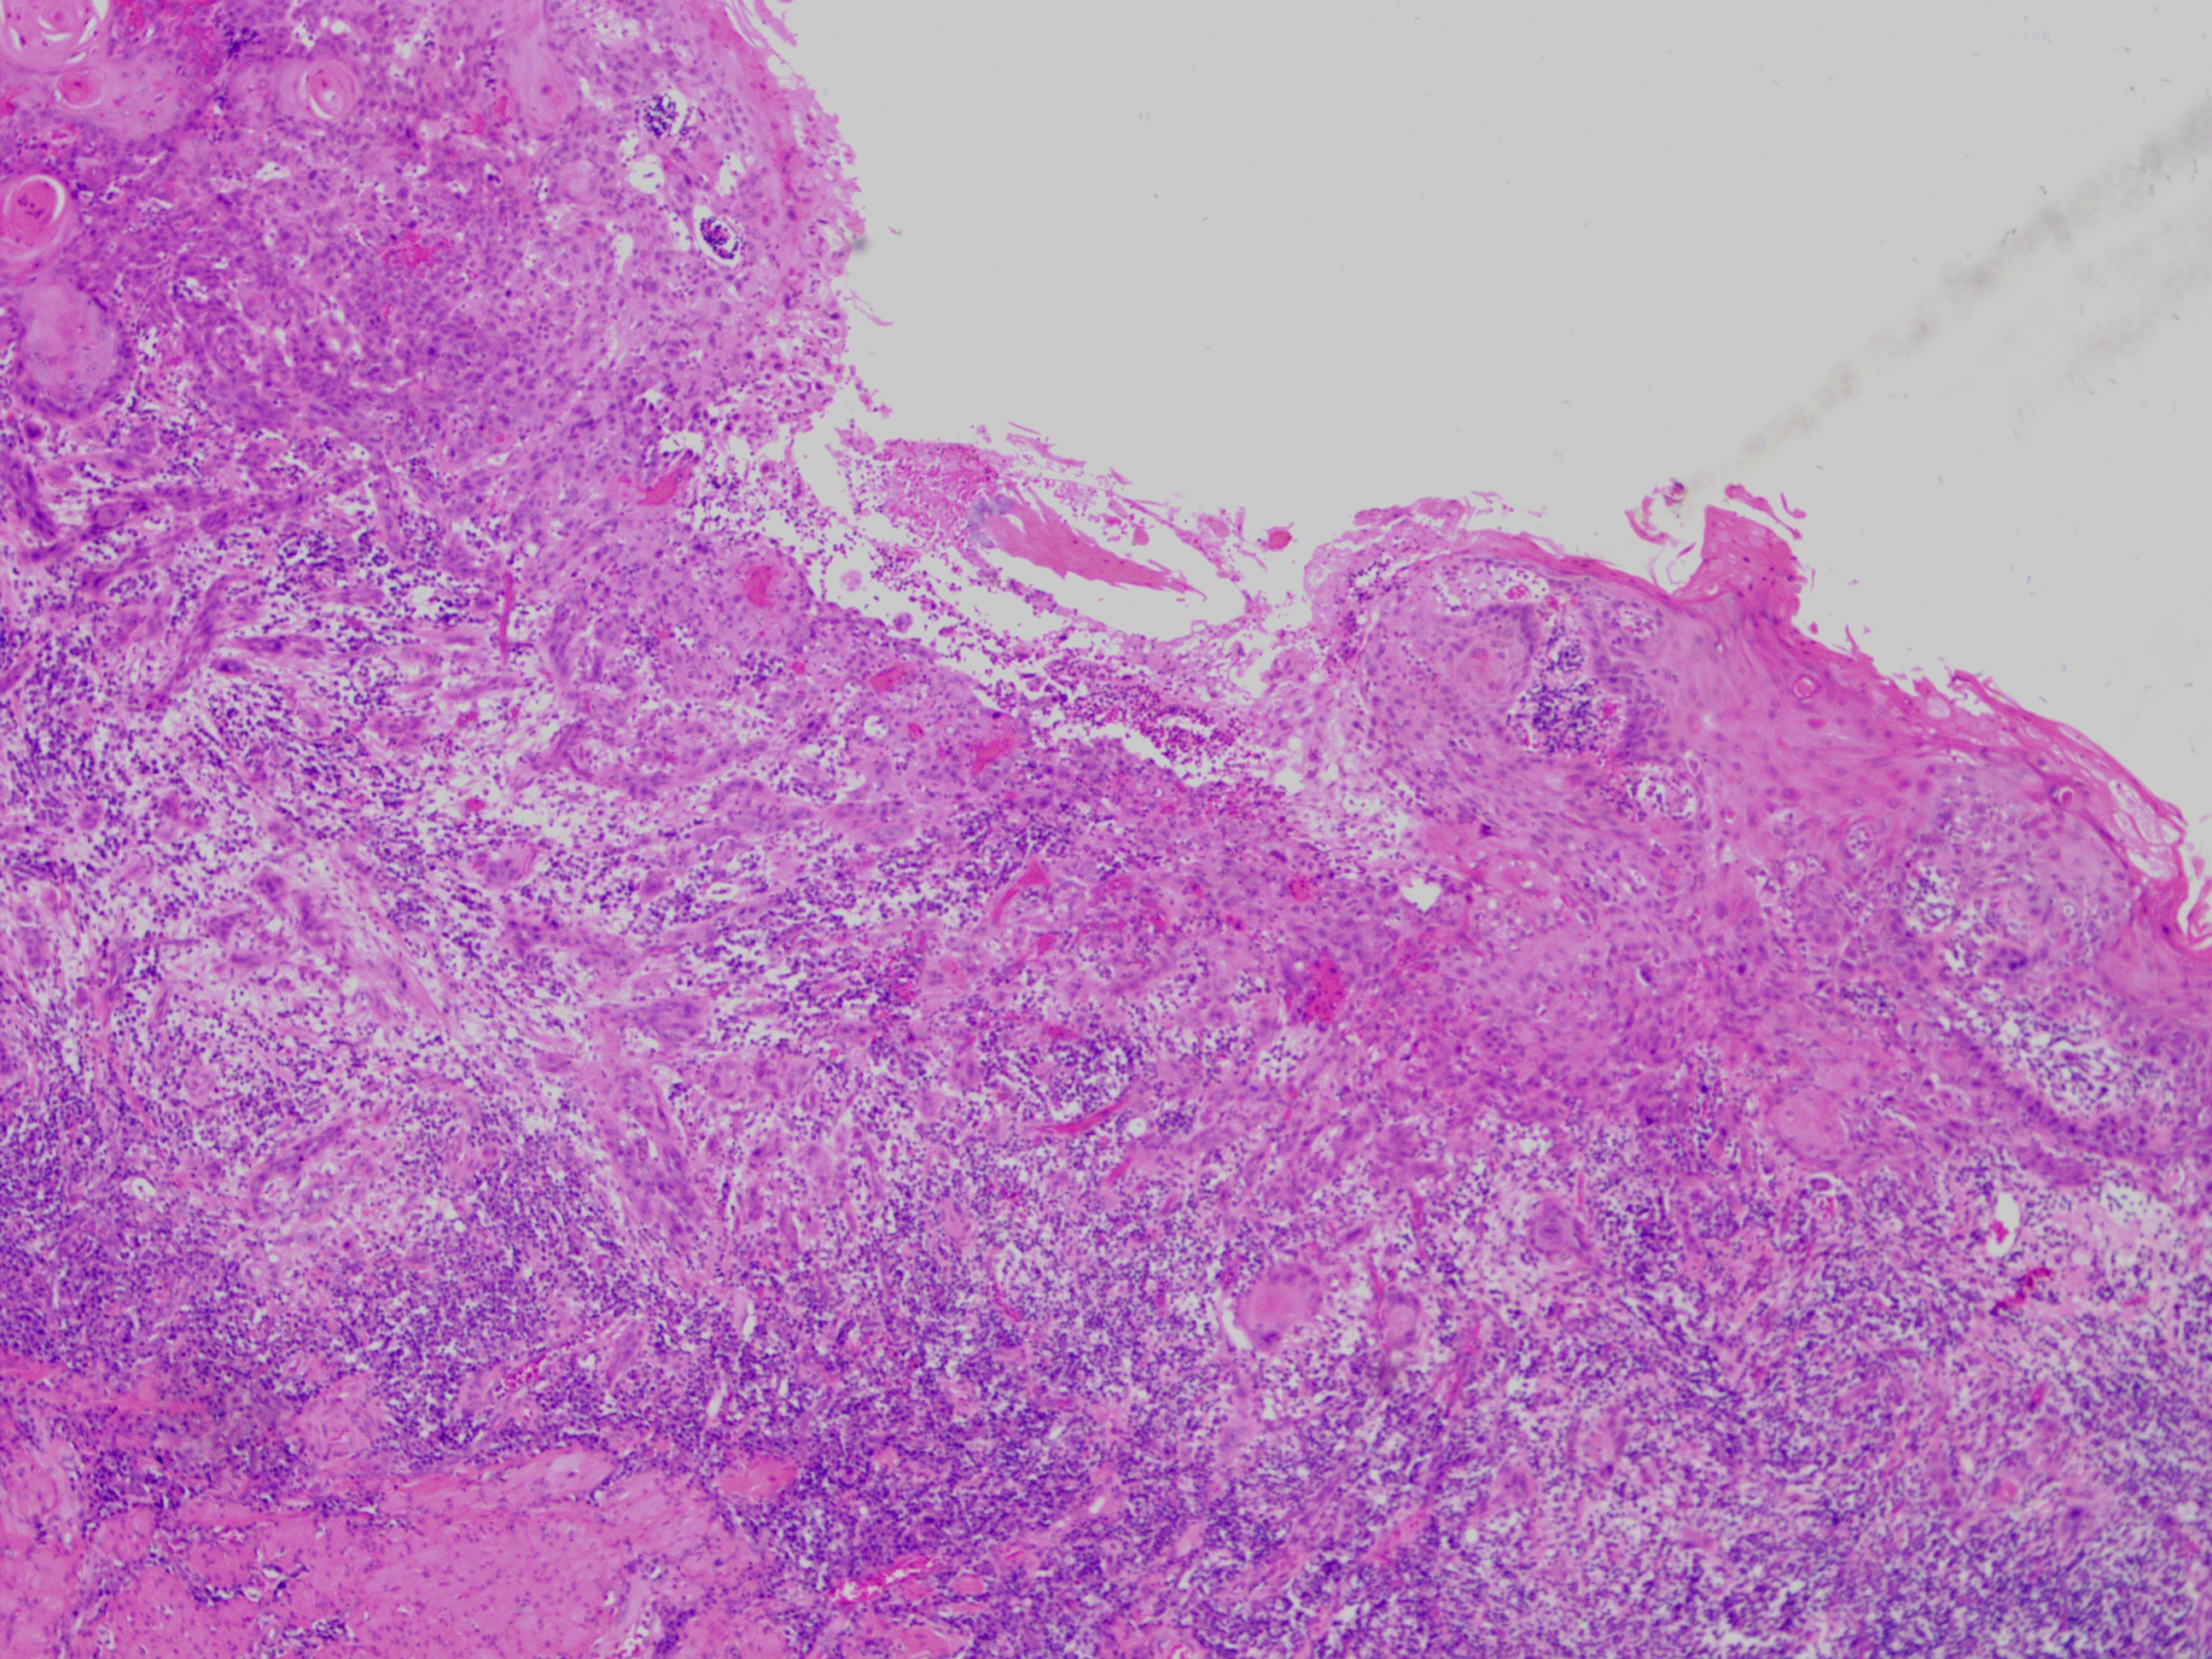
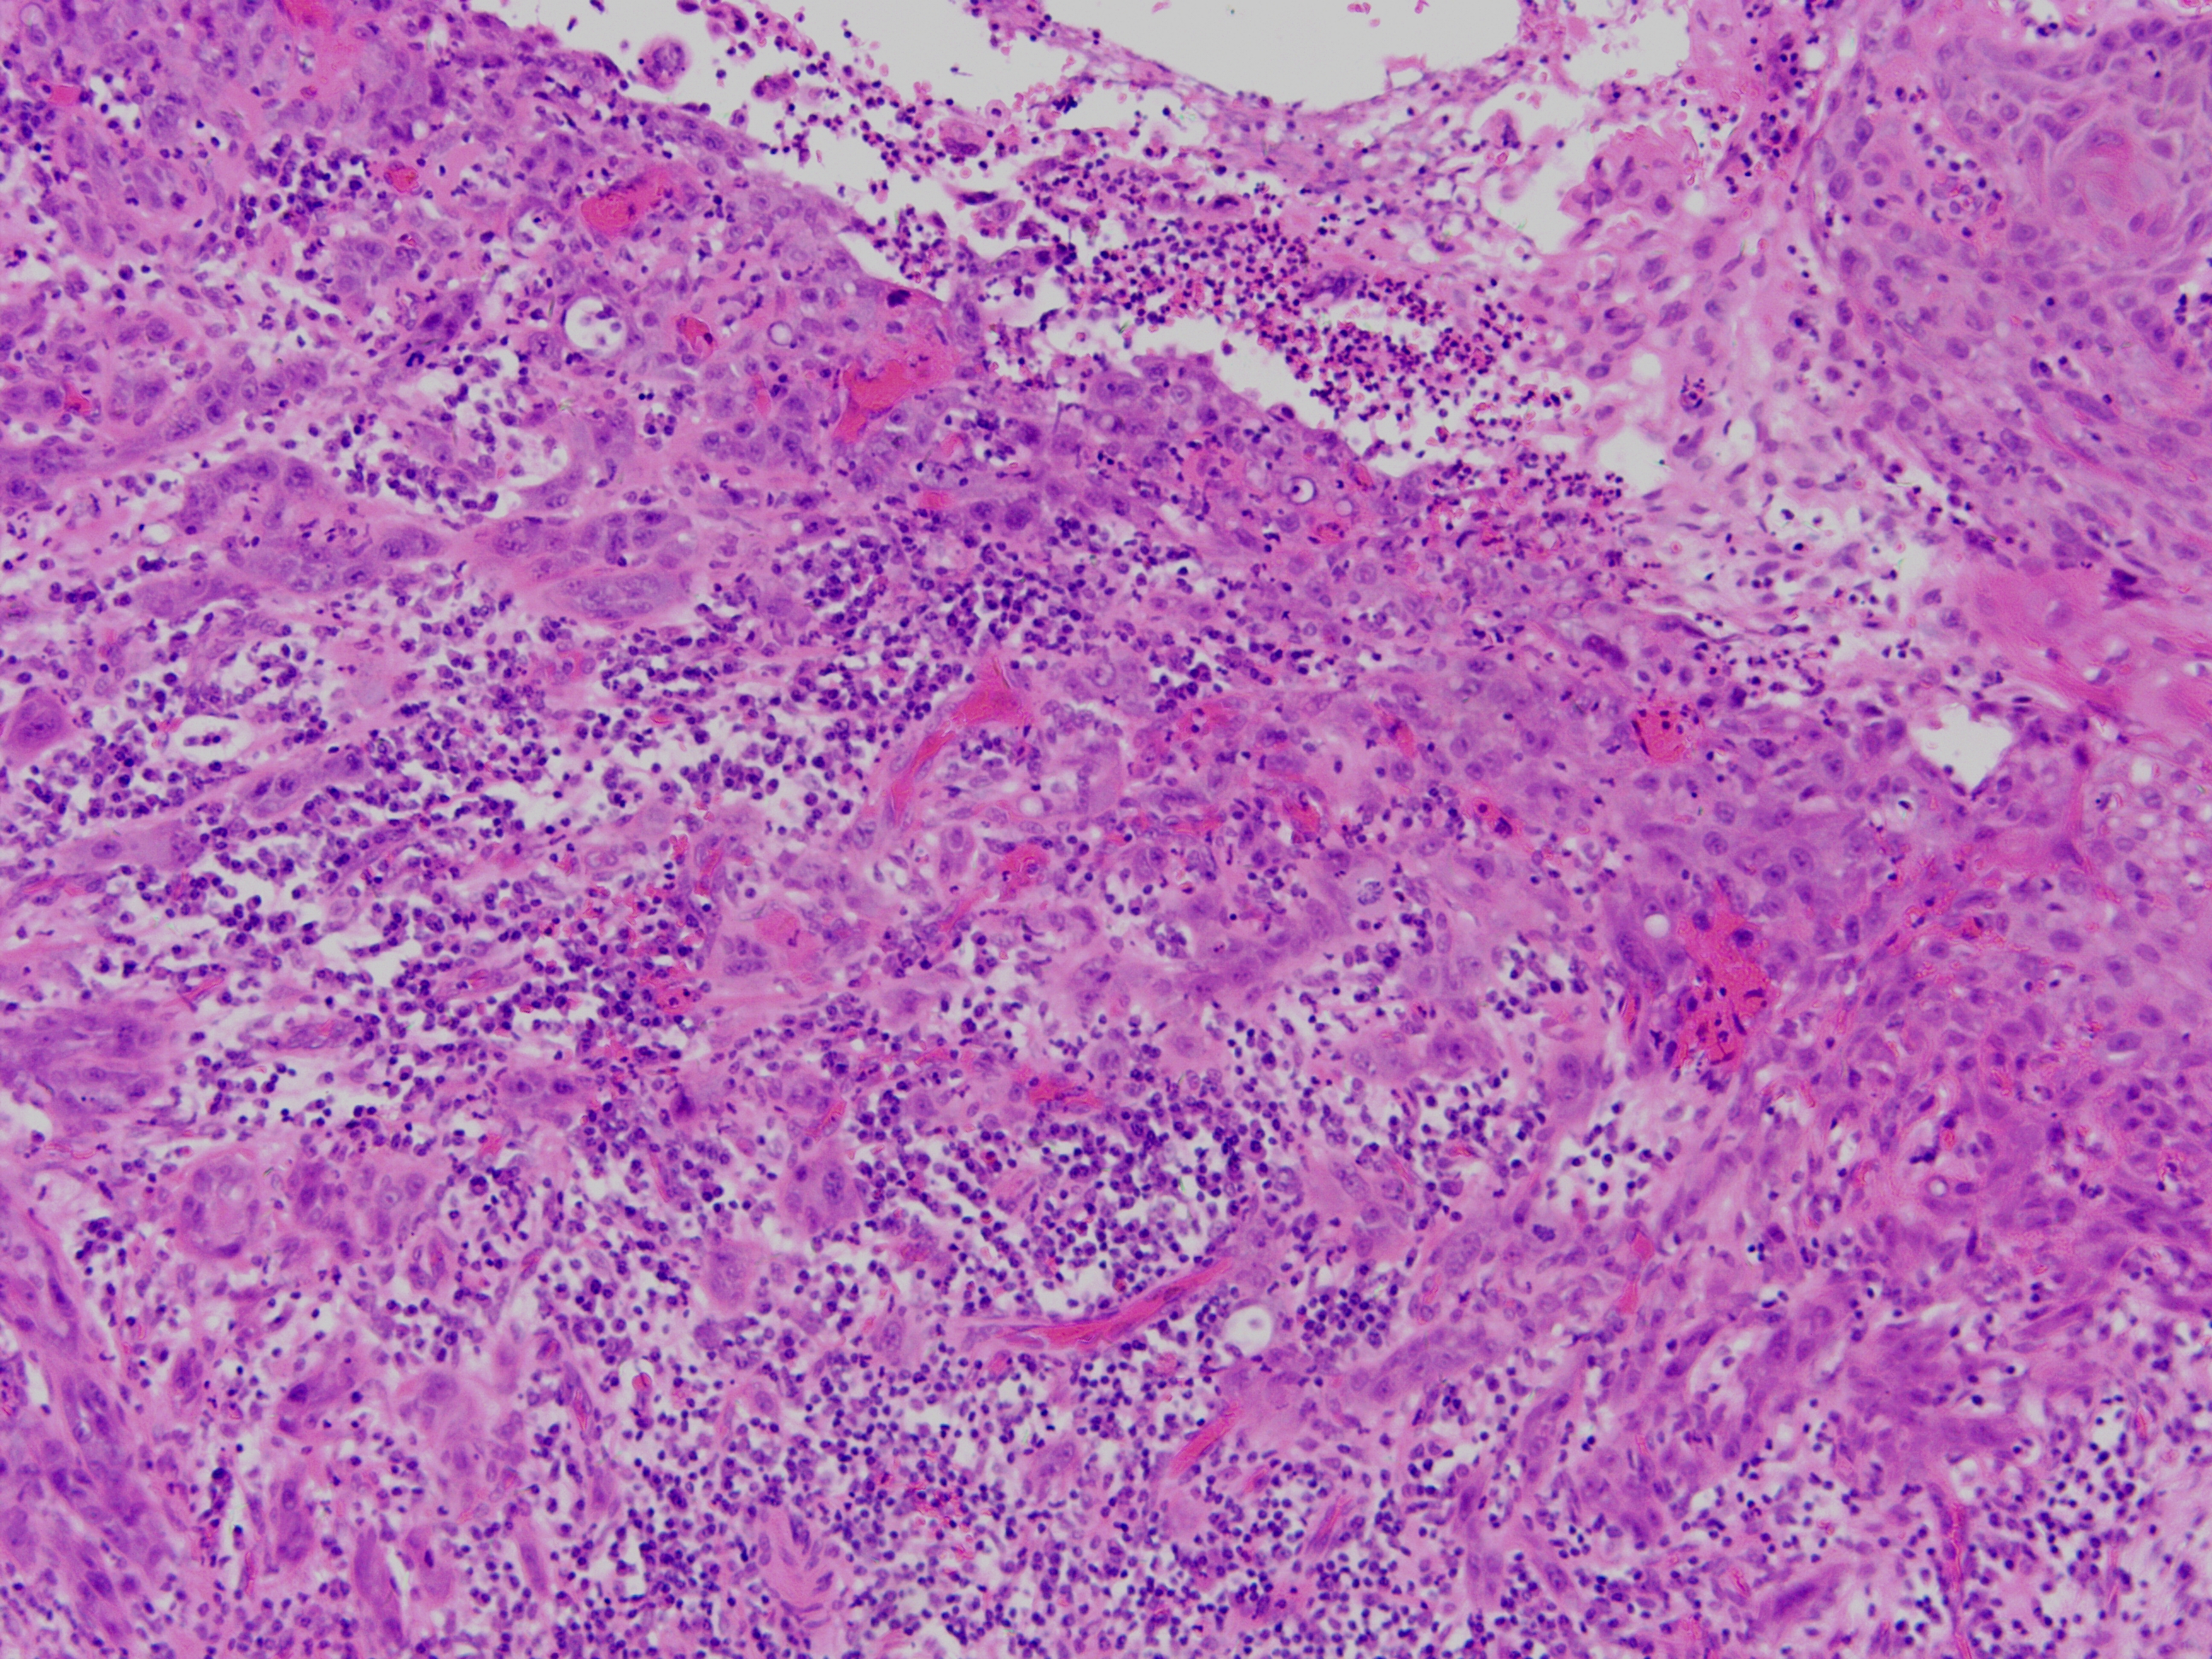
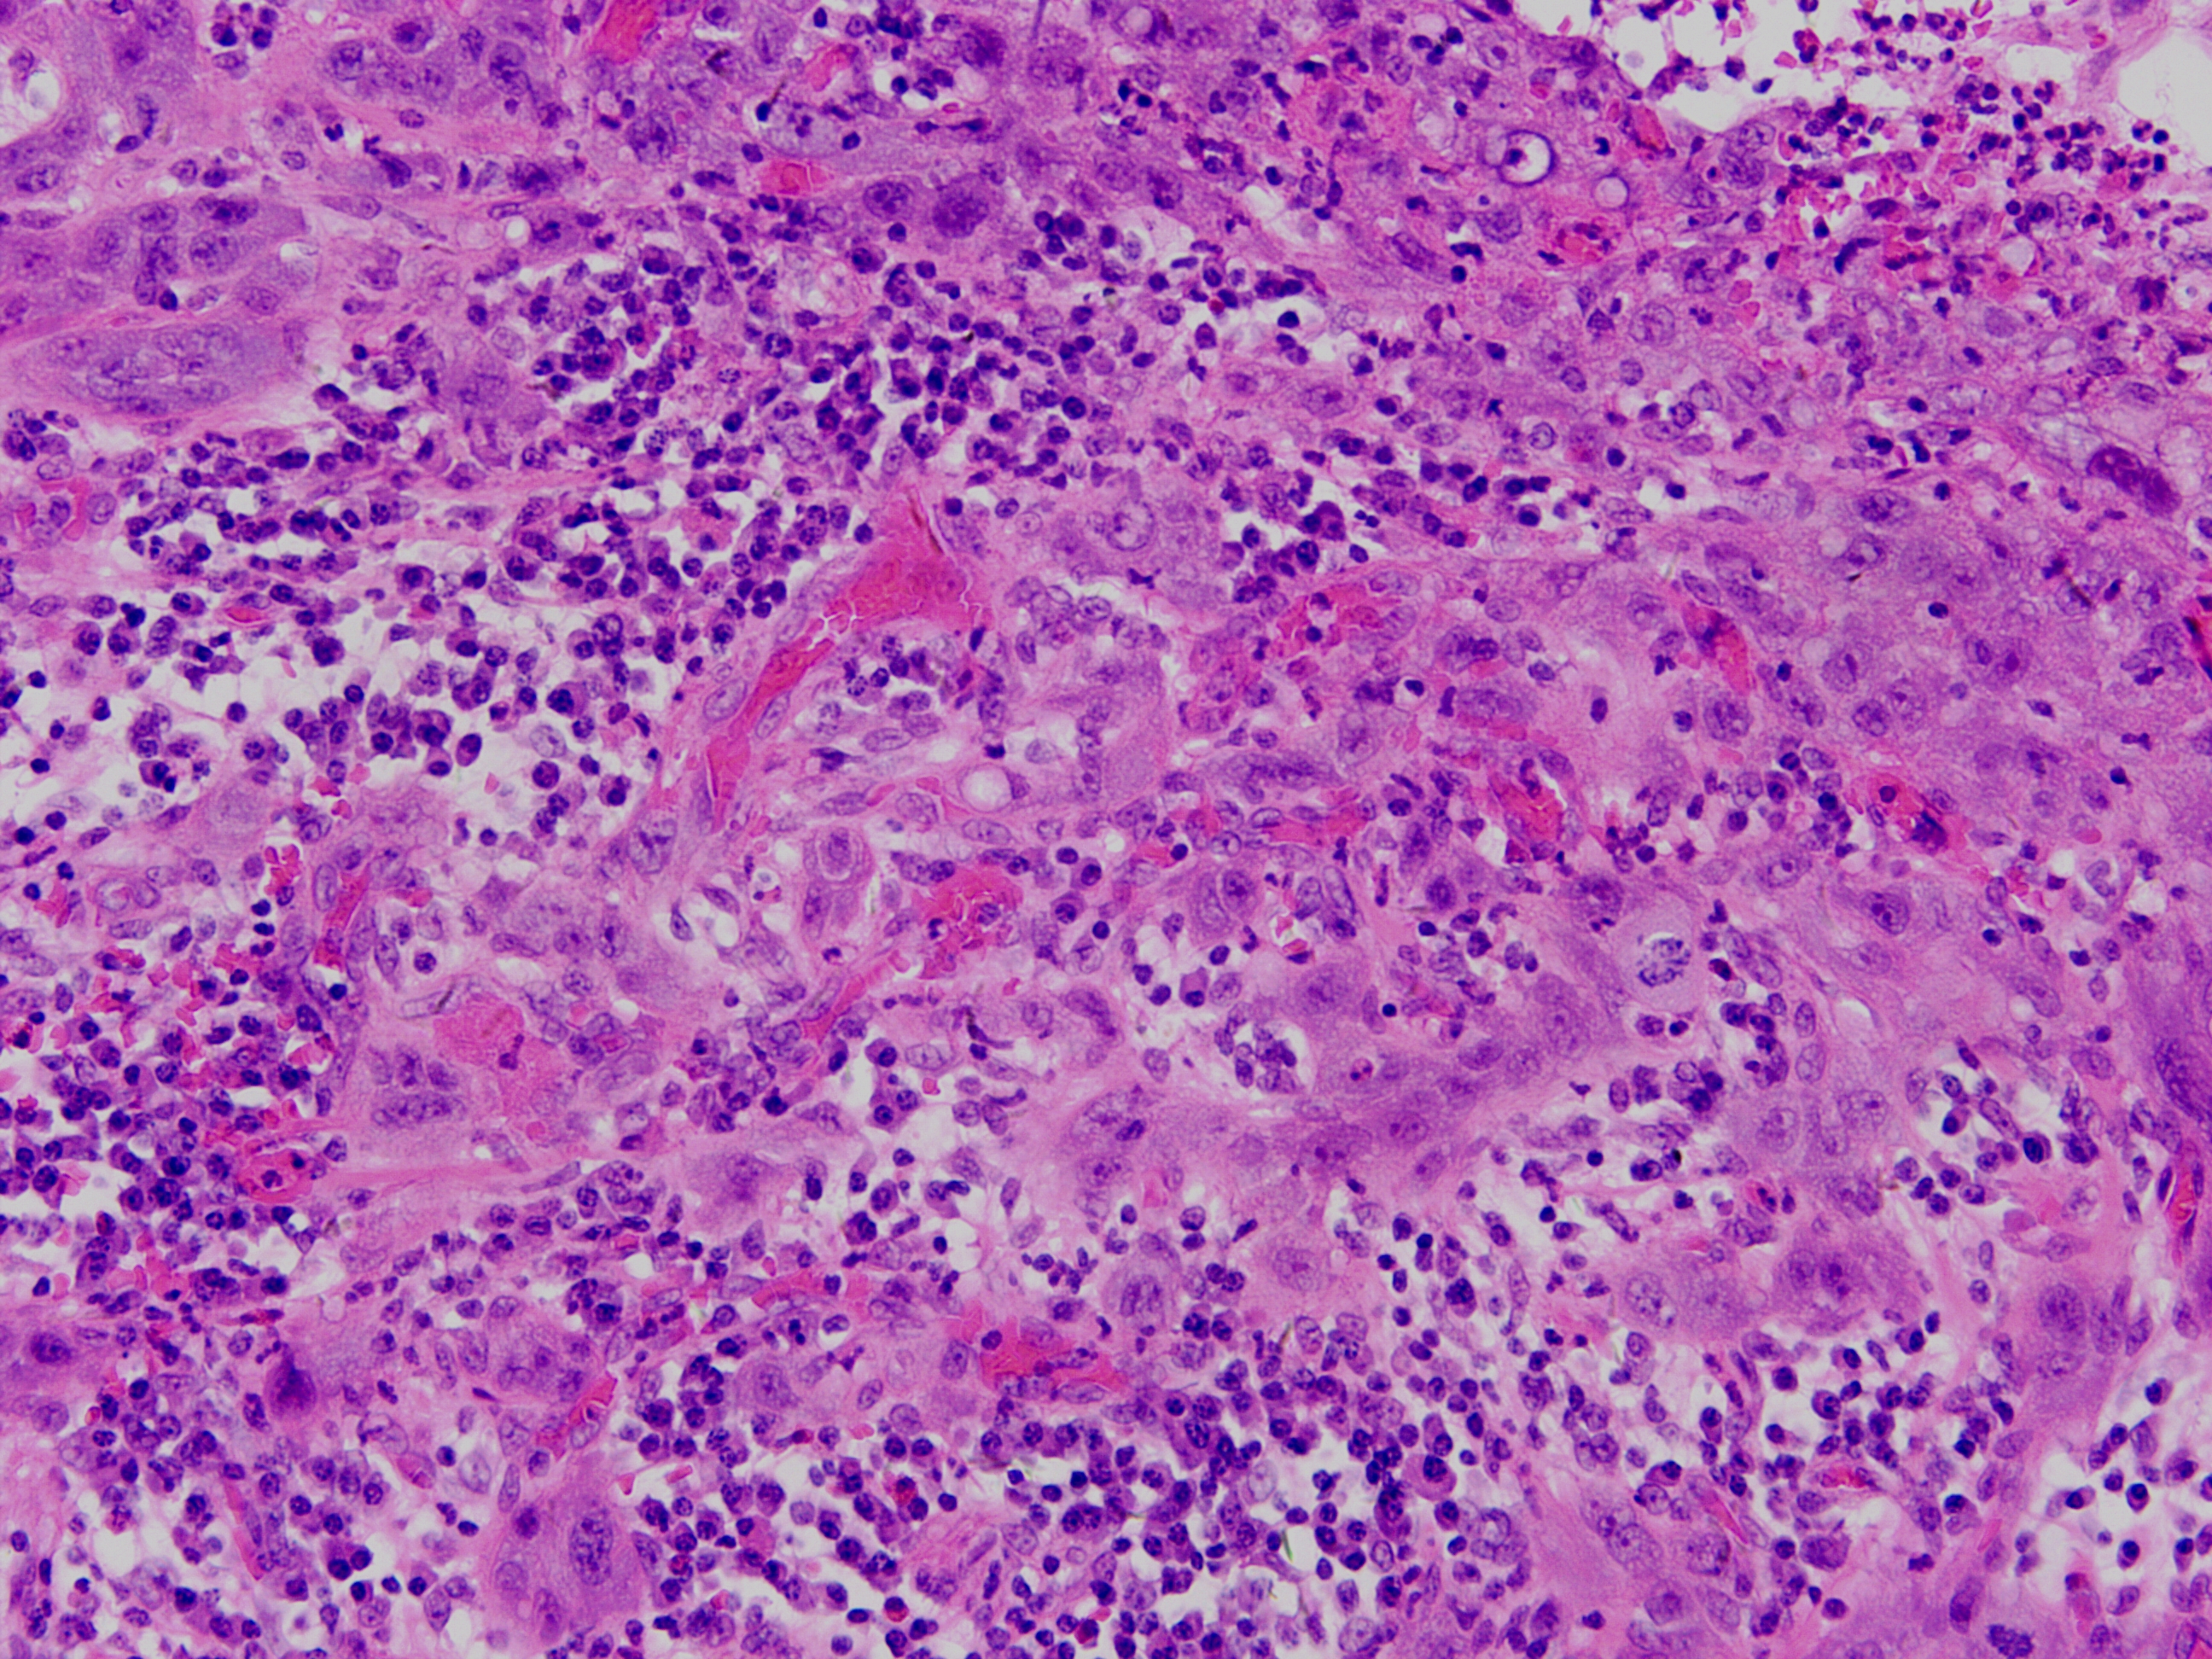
H&E section from the tongue showing the tumor core at total magnifications of 40×, 100× and 200×, in that order.
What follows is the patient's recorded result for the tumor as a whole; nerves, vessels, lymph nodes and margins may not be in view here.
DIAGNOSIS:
Squamous cell carcinoma (SCC), moderately differentiated.
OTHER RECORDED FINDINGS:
No evidence of intravascular tumor emboli, perineural invasion or lymph node metastasis is recorded. The surgical margin was clear of tumor.